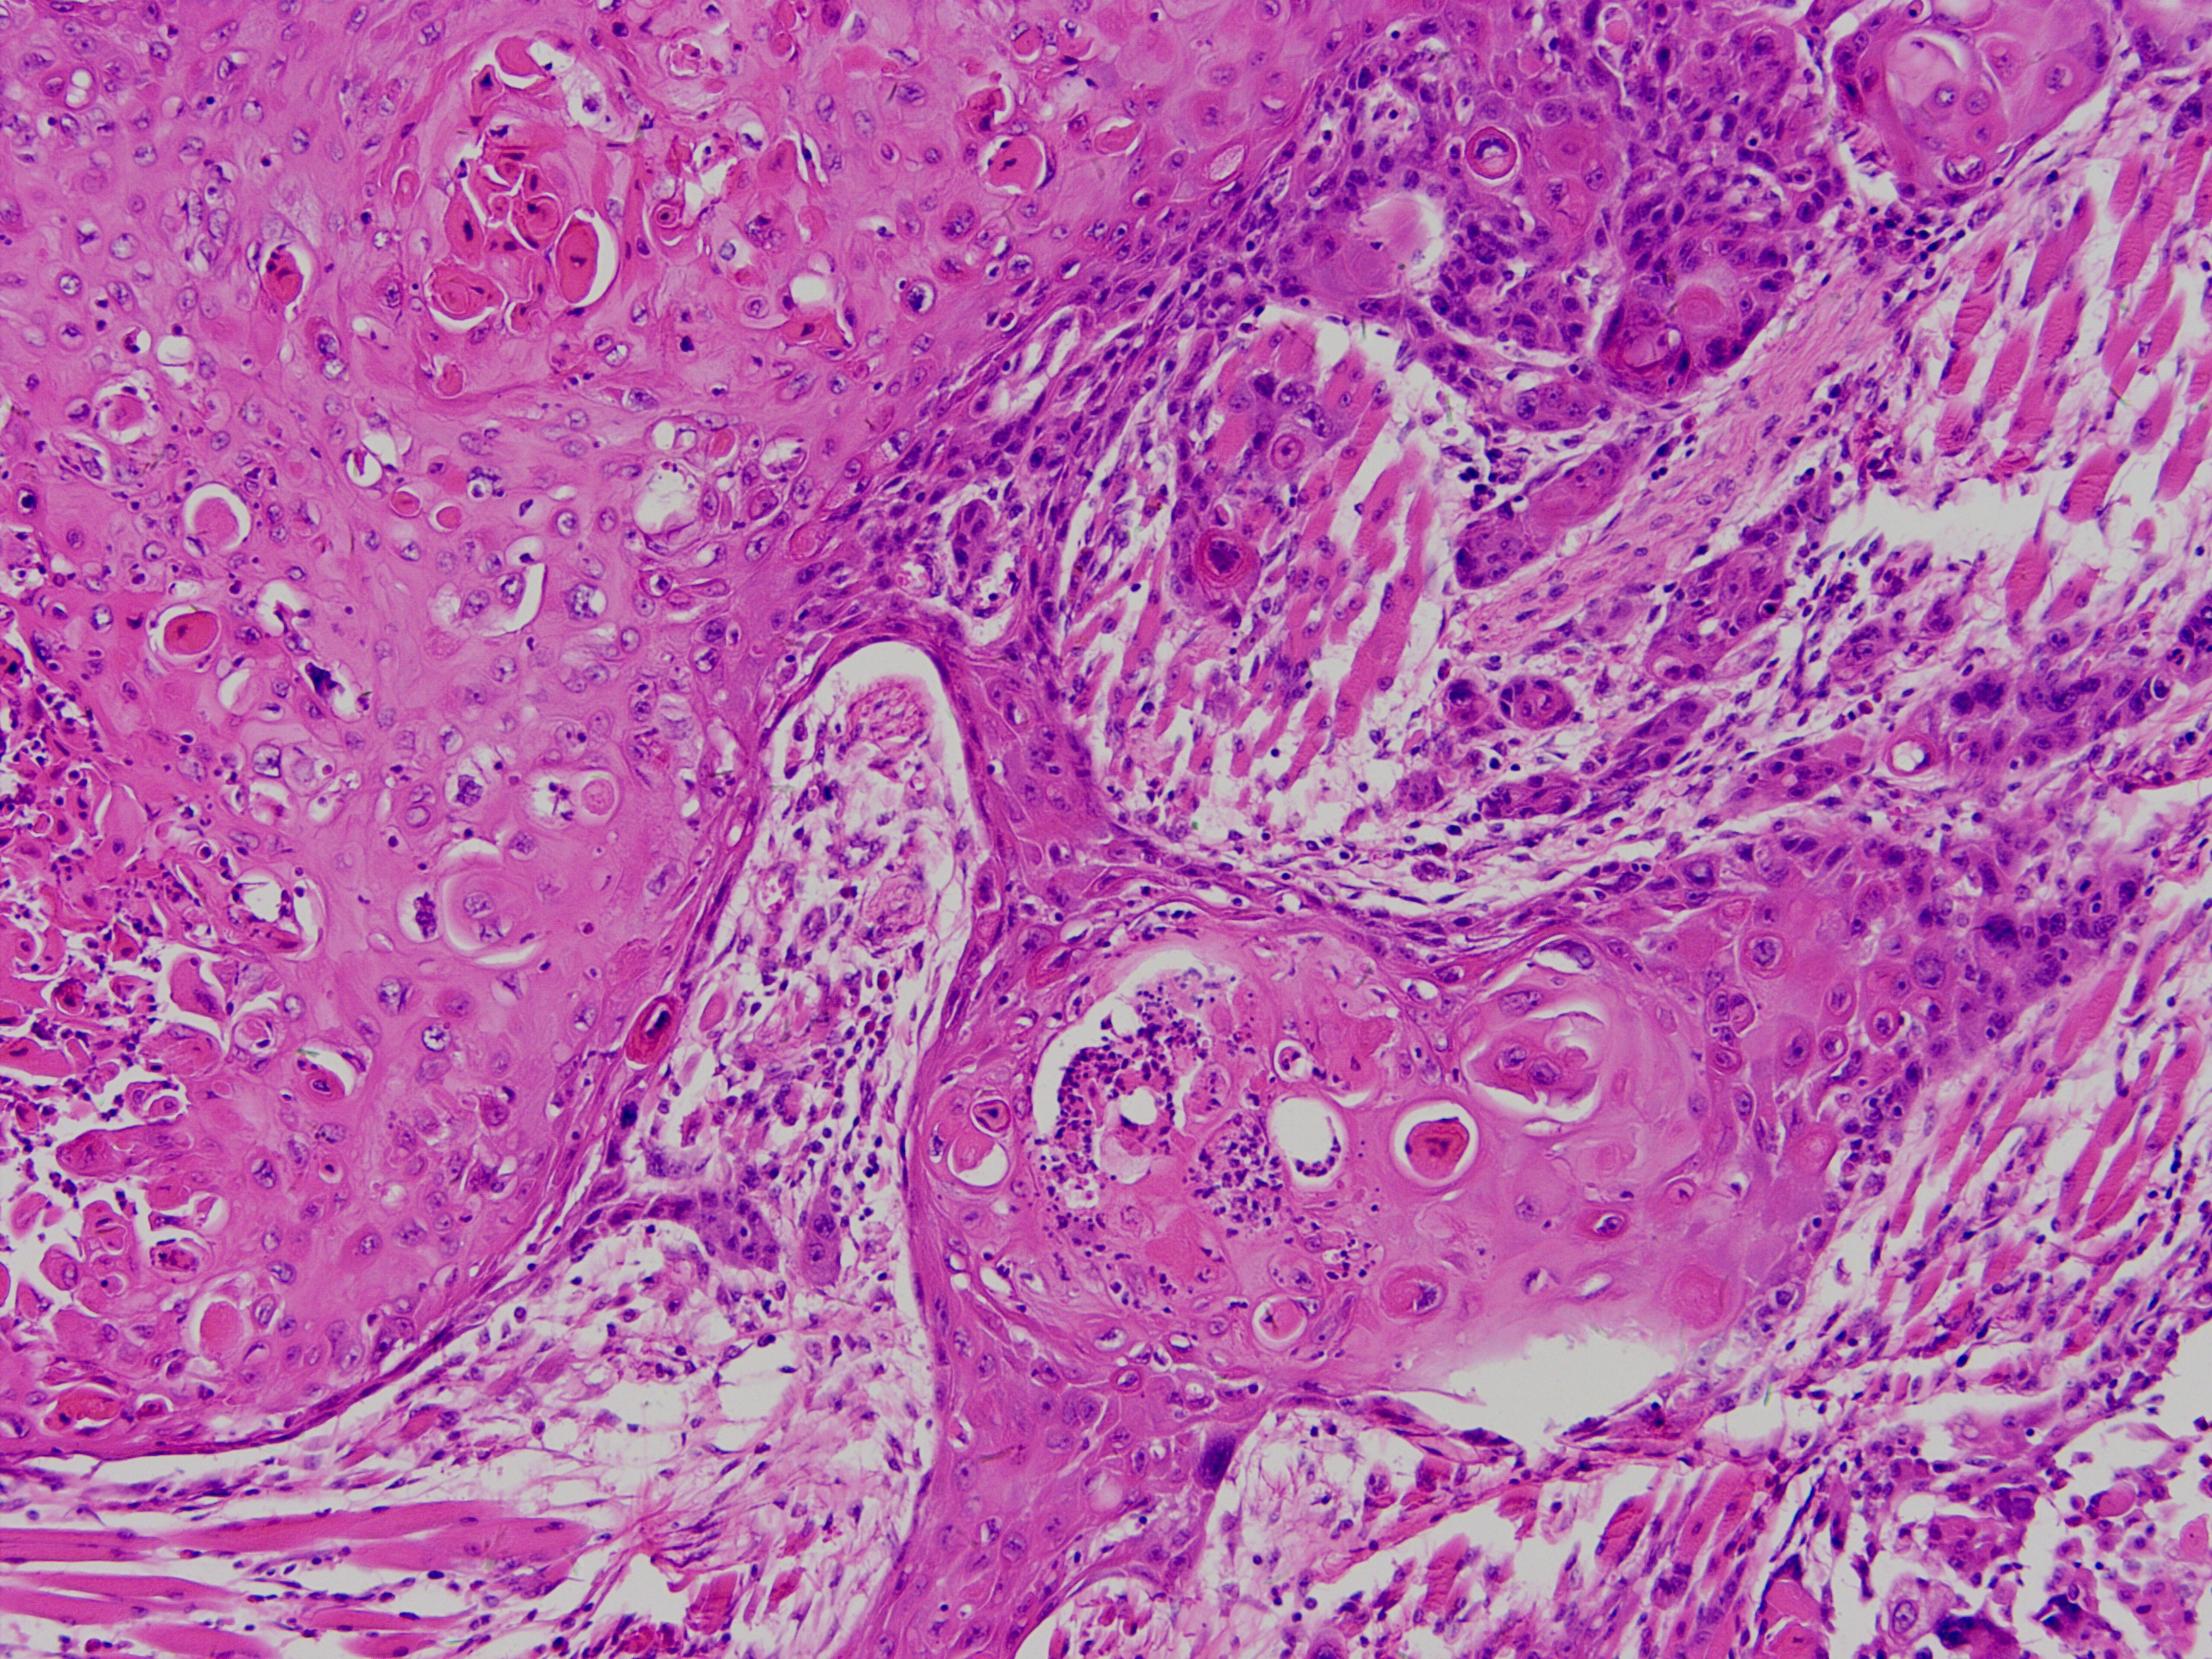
View 1: ×100.
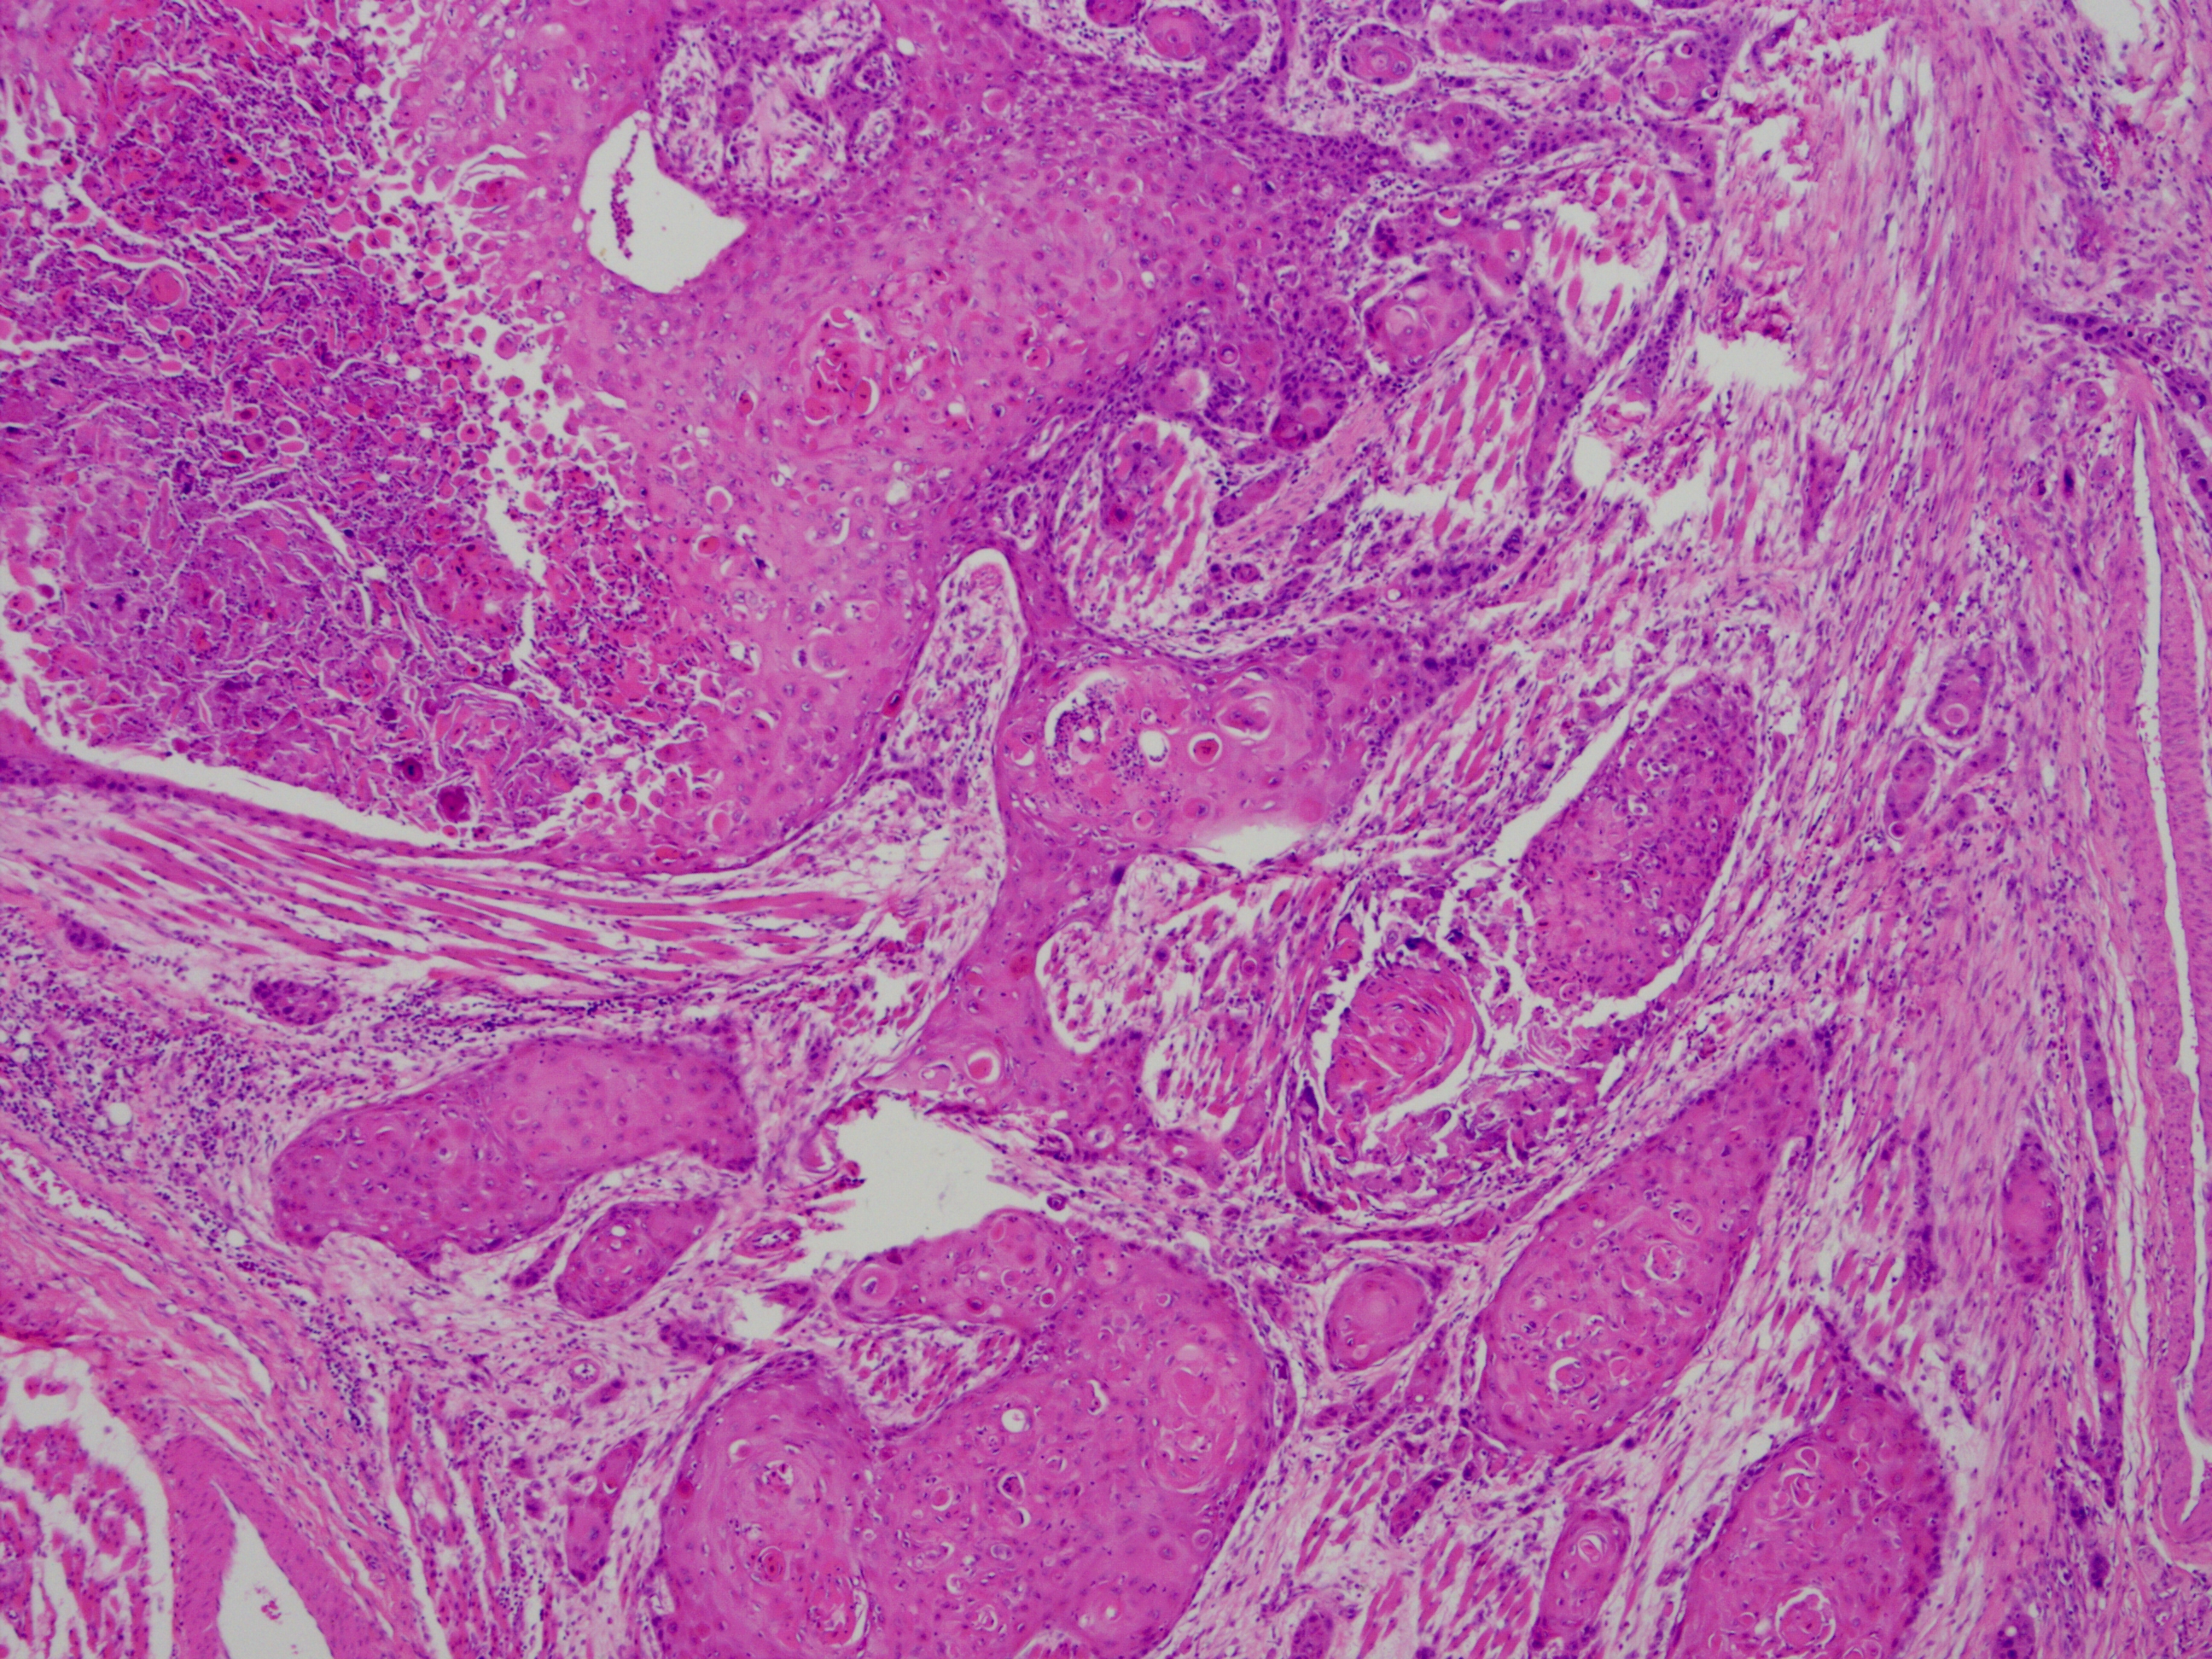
View 2: ×40.
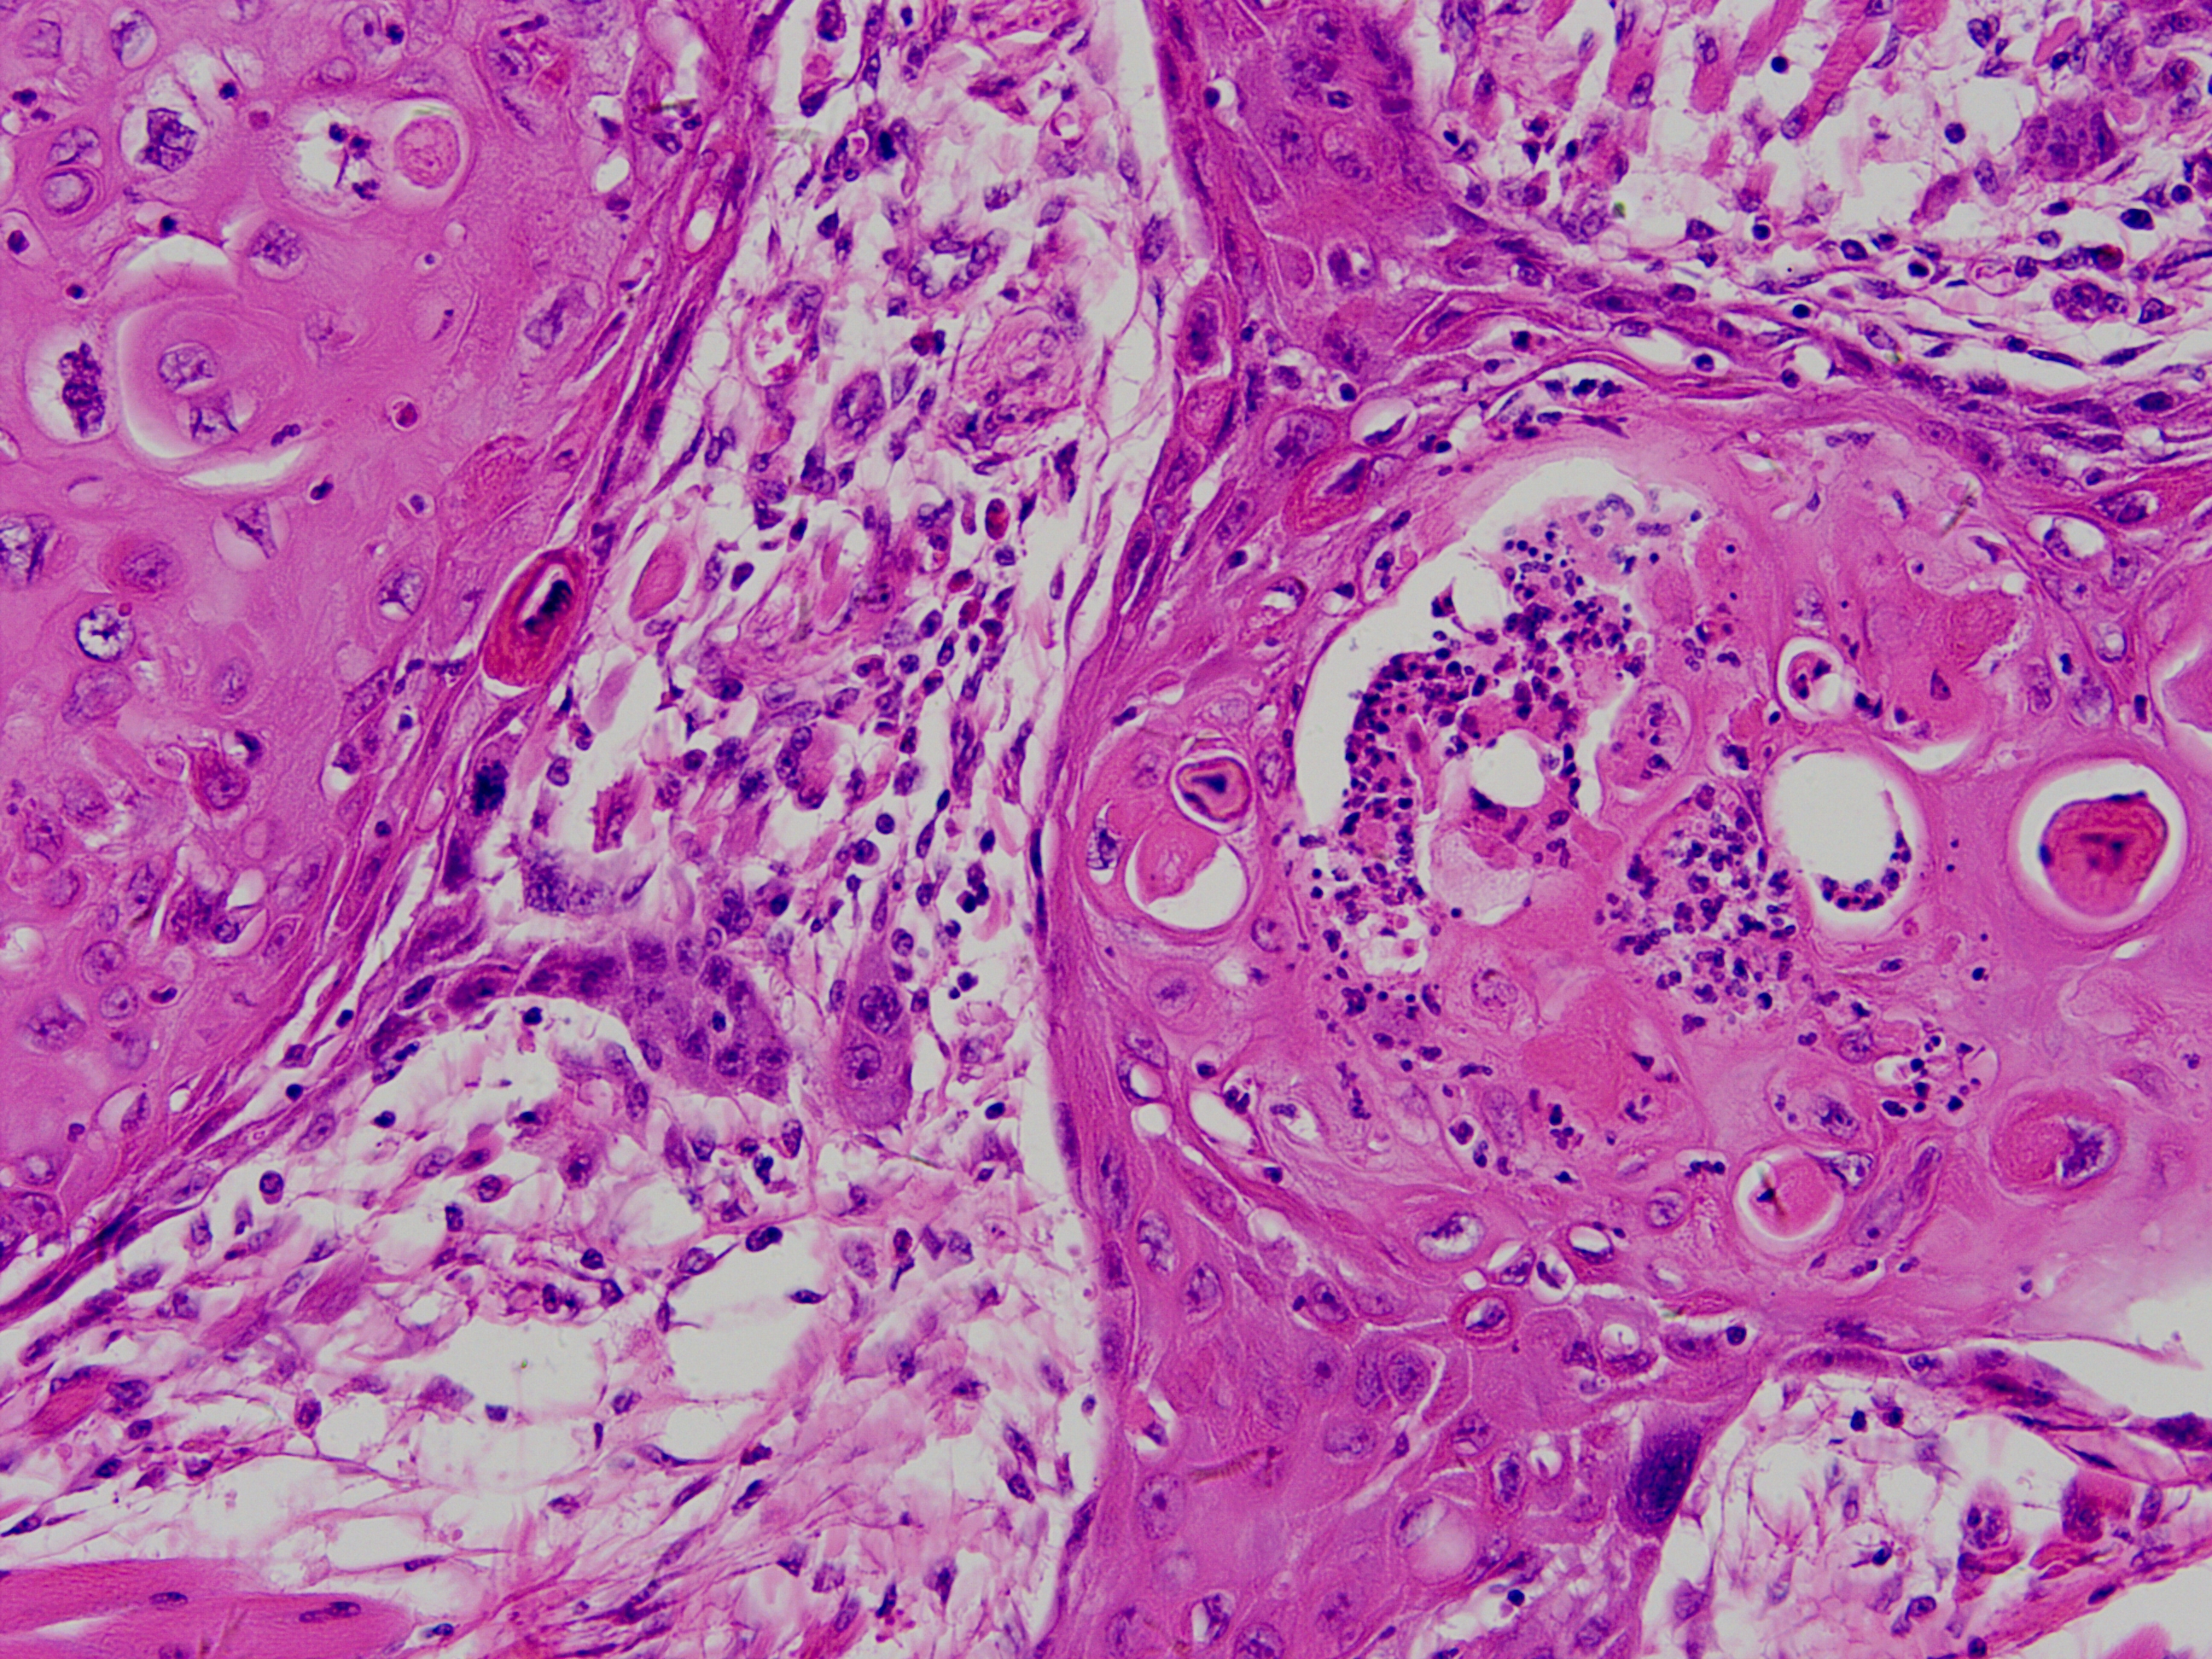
View 3: ×200.
H&E-stained tissue from a patient who had surgery for a lesion of the tongue. The photos show the central part of the tumor.
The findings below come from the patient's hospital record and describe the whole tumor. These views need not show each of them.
The patient's tumor was reported as squamous cell carcinoma (SCC), moderately differentiated. The record does not list vascular invasion, perineural invasion or regional lymph node metastasis. The resection margin was recorded as negative.